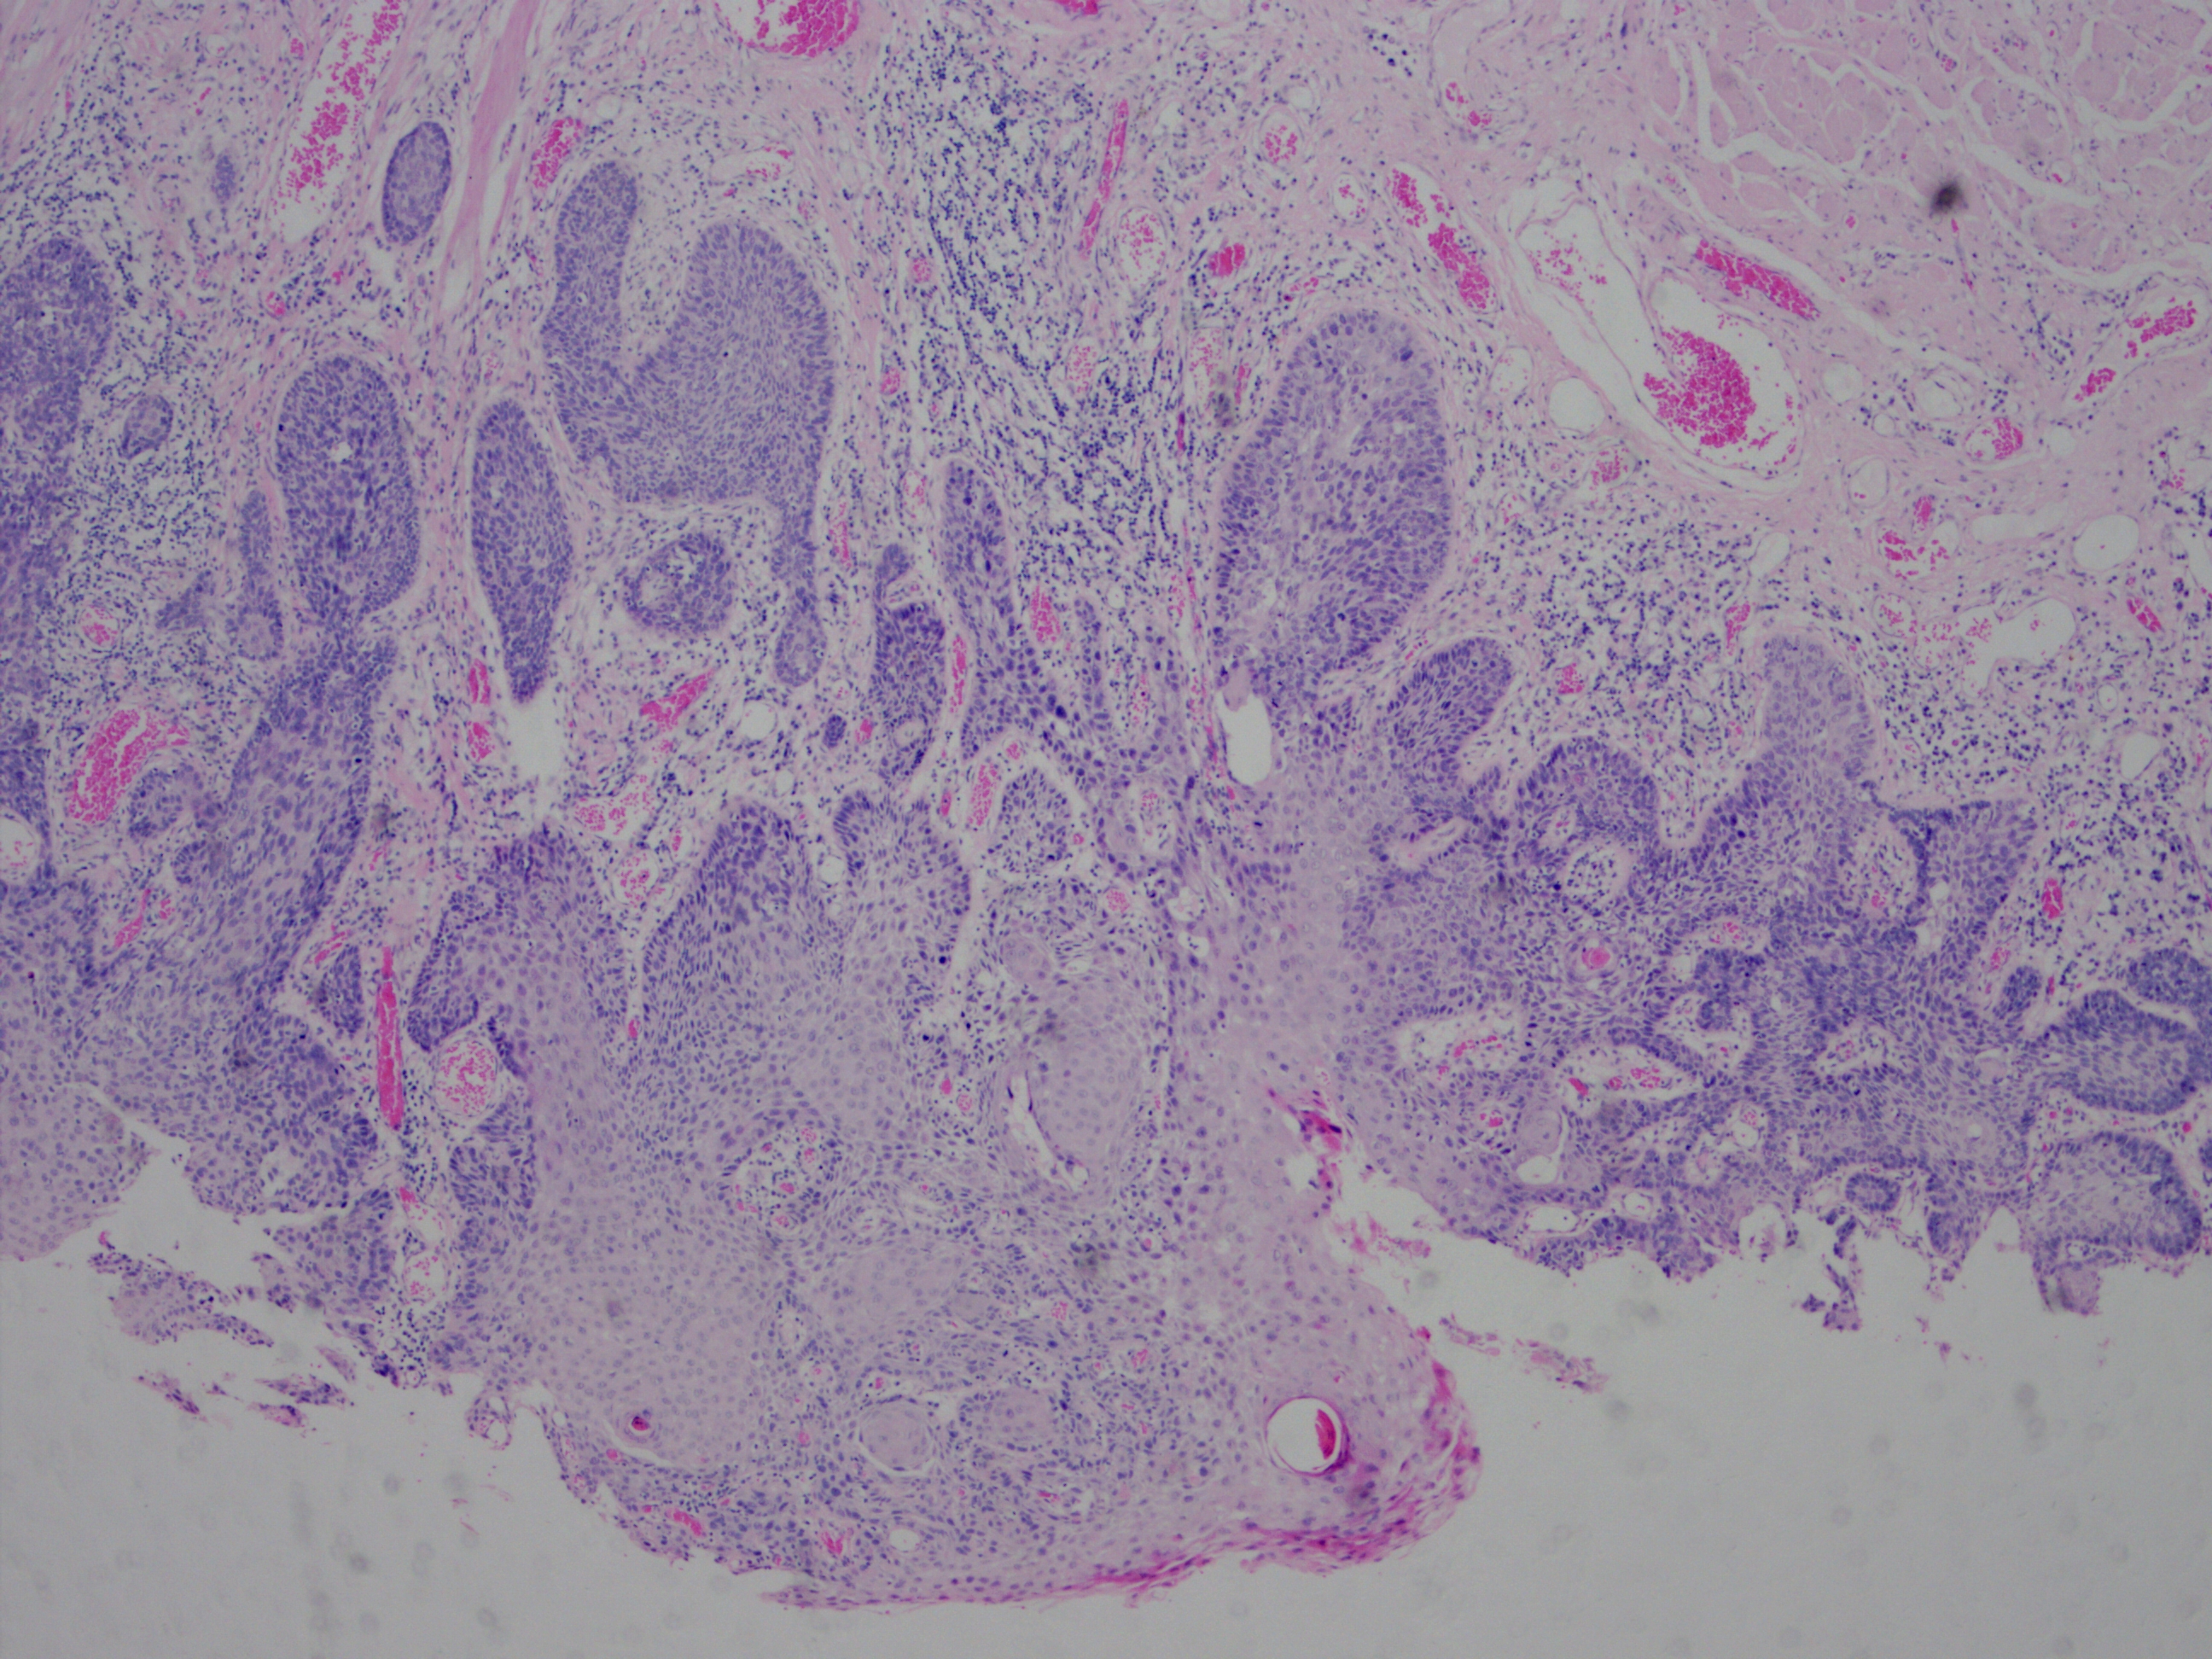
Image 1: H&E stain, original magnification ×40.
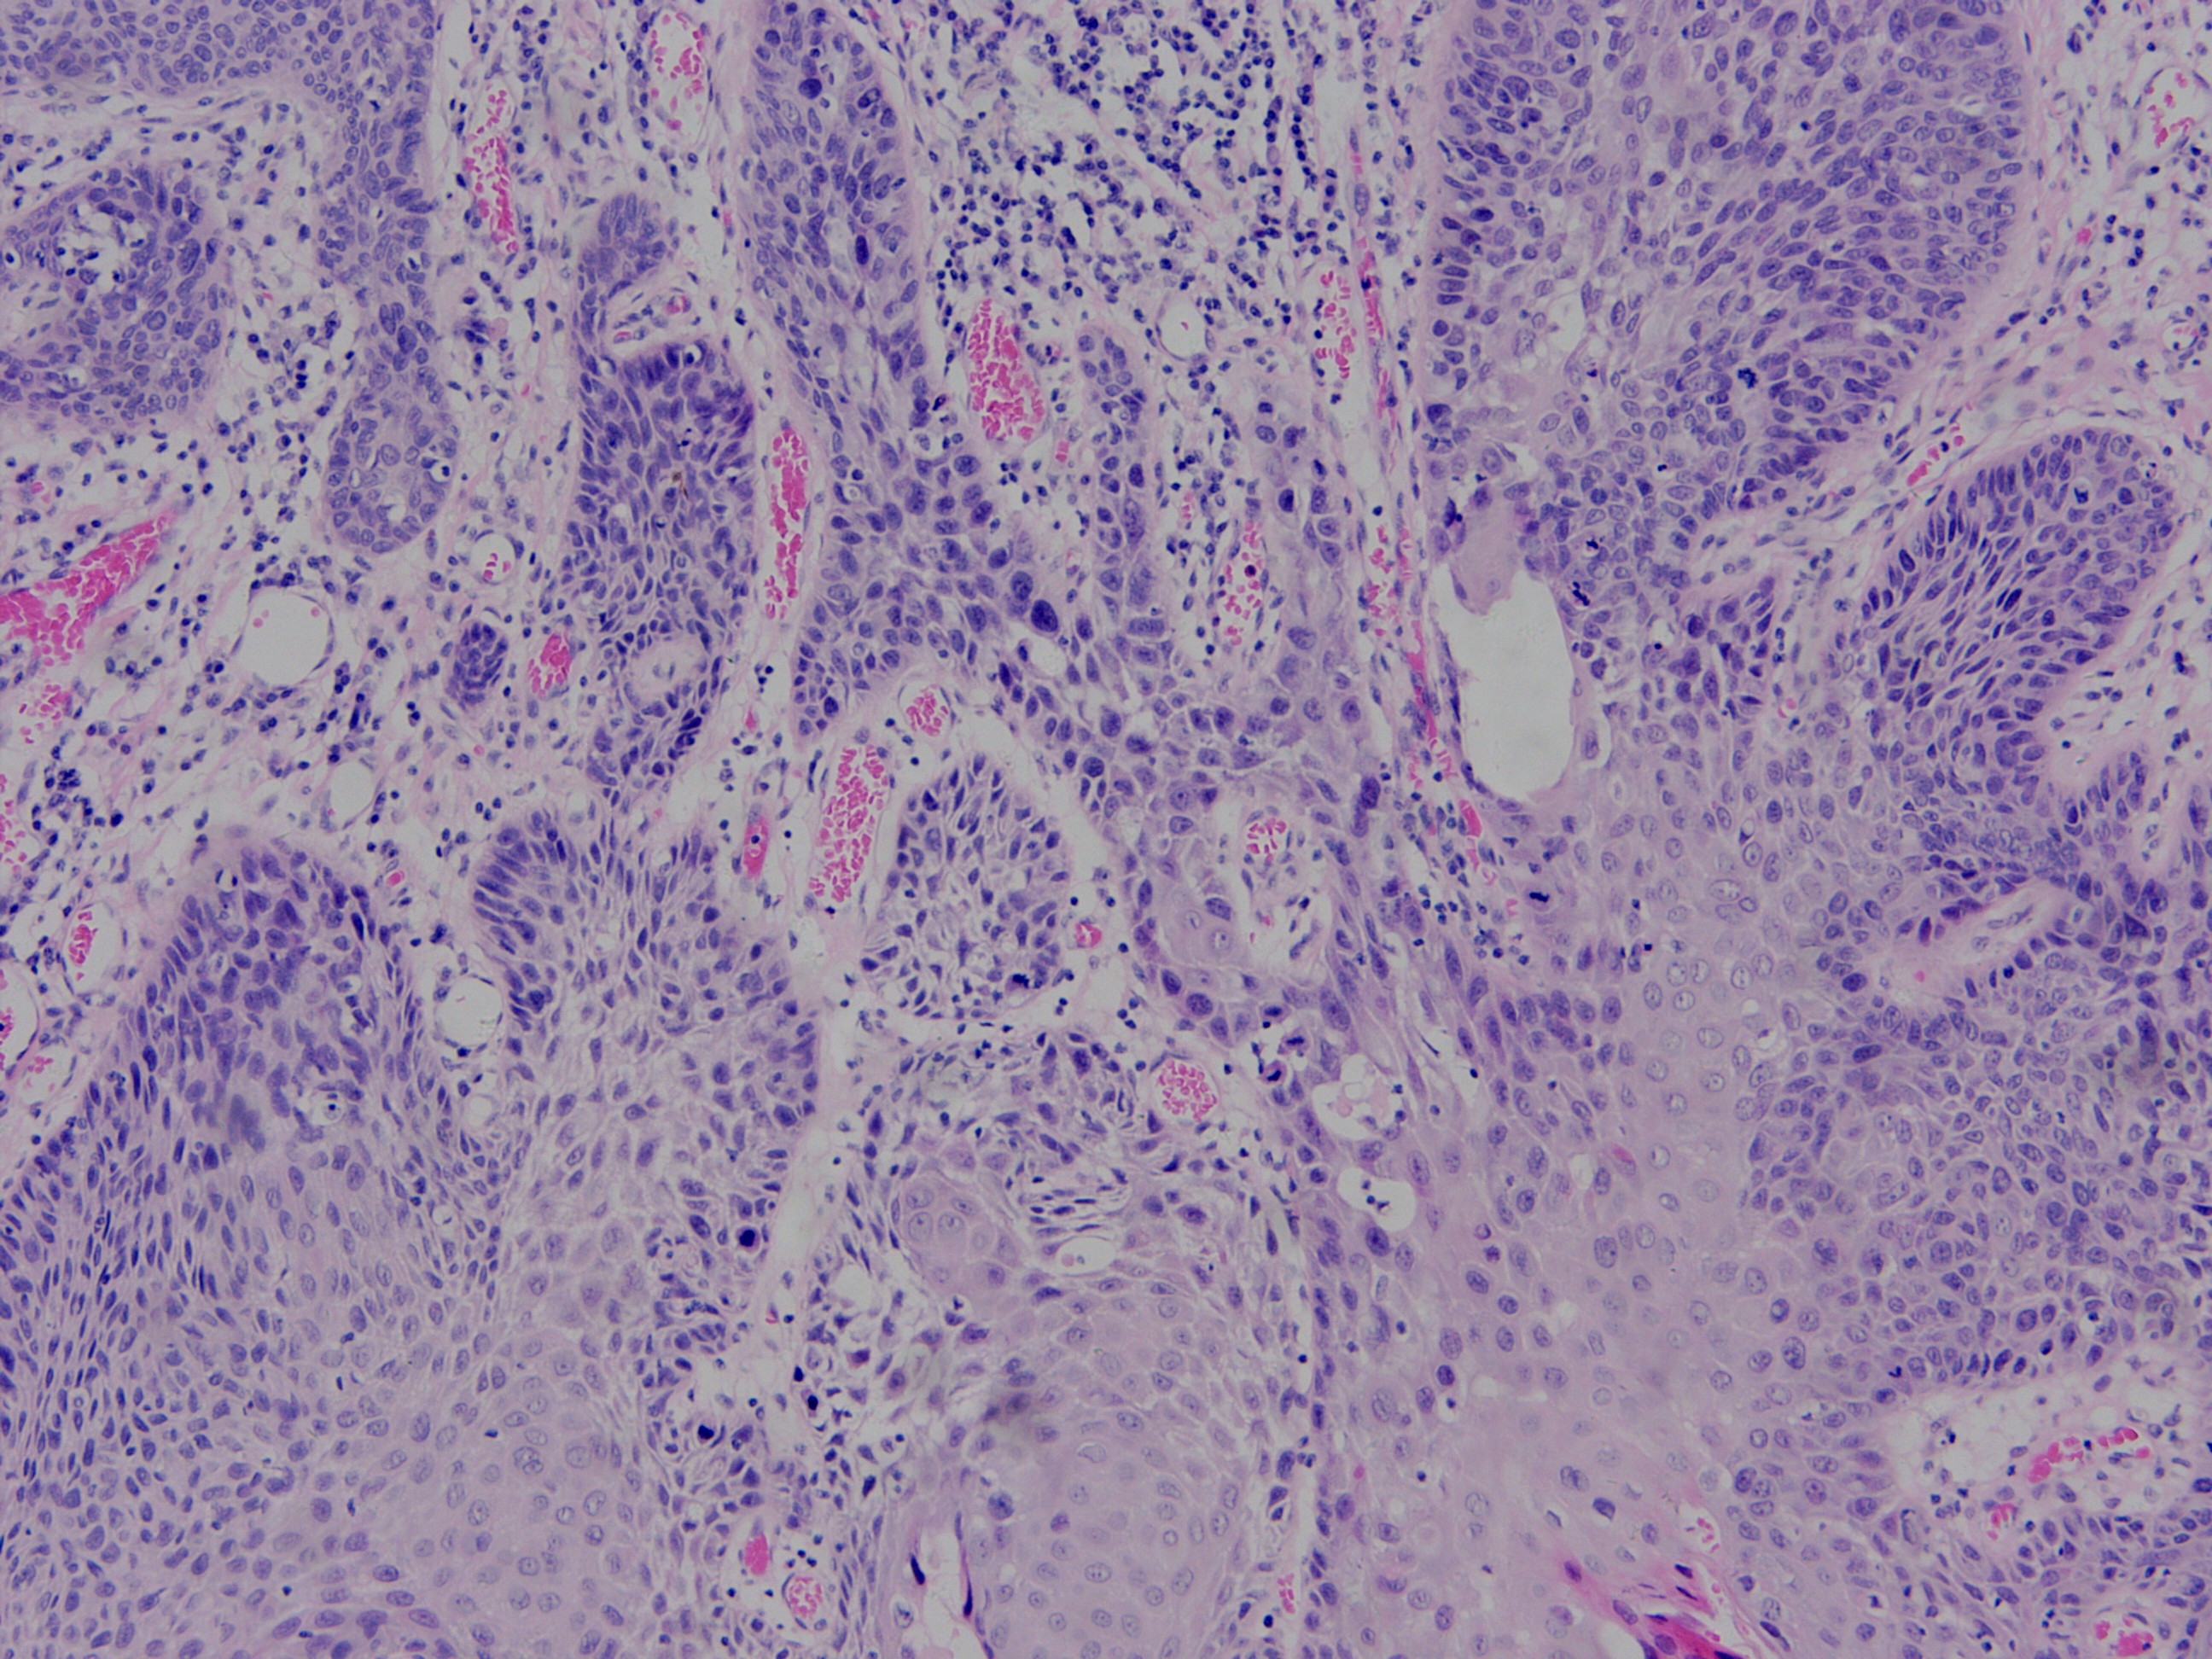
Image 2: H&E stain, original magnification ×100.
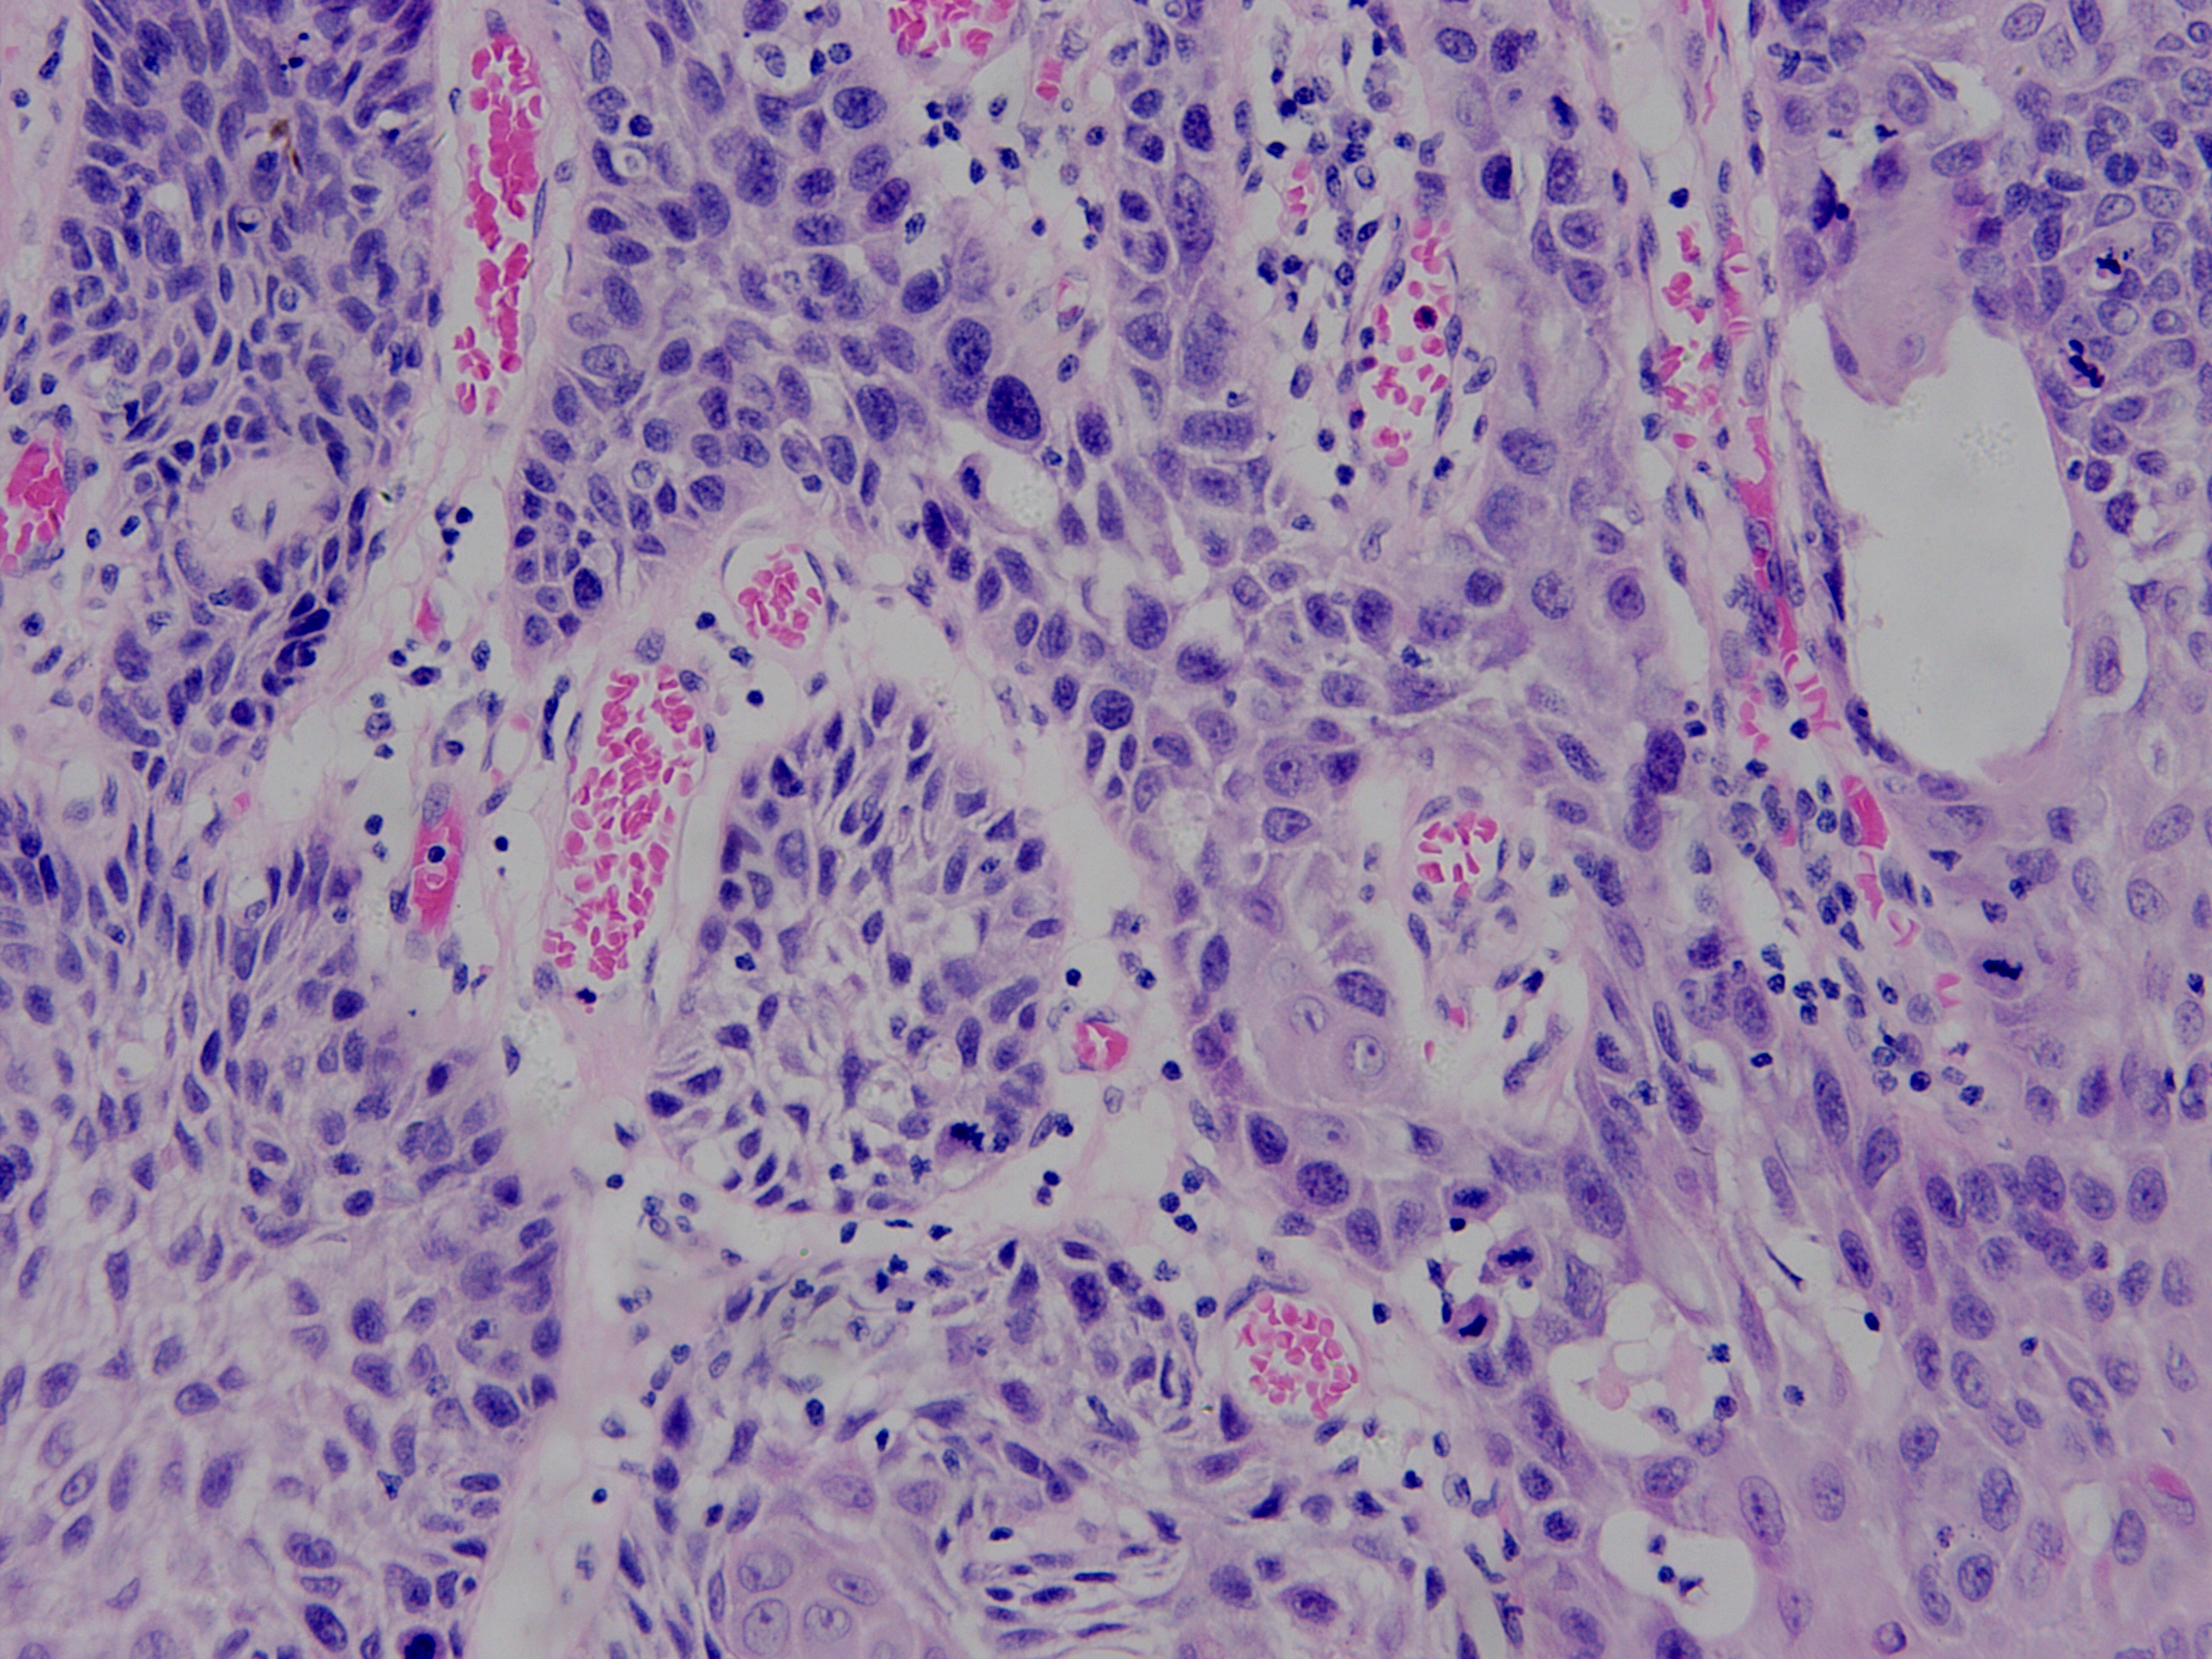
Image 3: H&E stain, original magnification ×200.
H&E-stained tissue from a patient who had surgery for a lesion of the tongue. The photos show the core of the tumor.
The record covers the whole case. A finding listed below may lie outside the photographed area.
{"diagnosis": "squamous cell carcinoma", "differentiation": "moderately differentiated", "recorded_in_chart": {"vascular_invasion": false, "perineural_invasion": false, "lymph_node_metastasis": false, "surgical_margin": "clear of tumor"}}